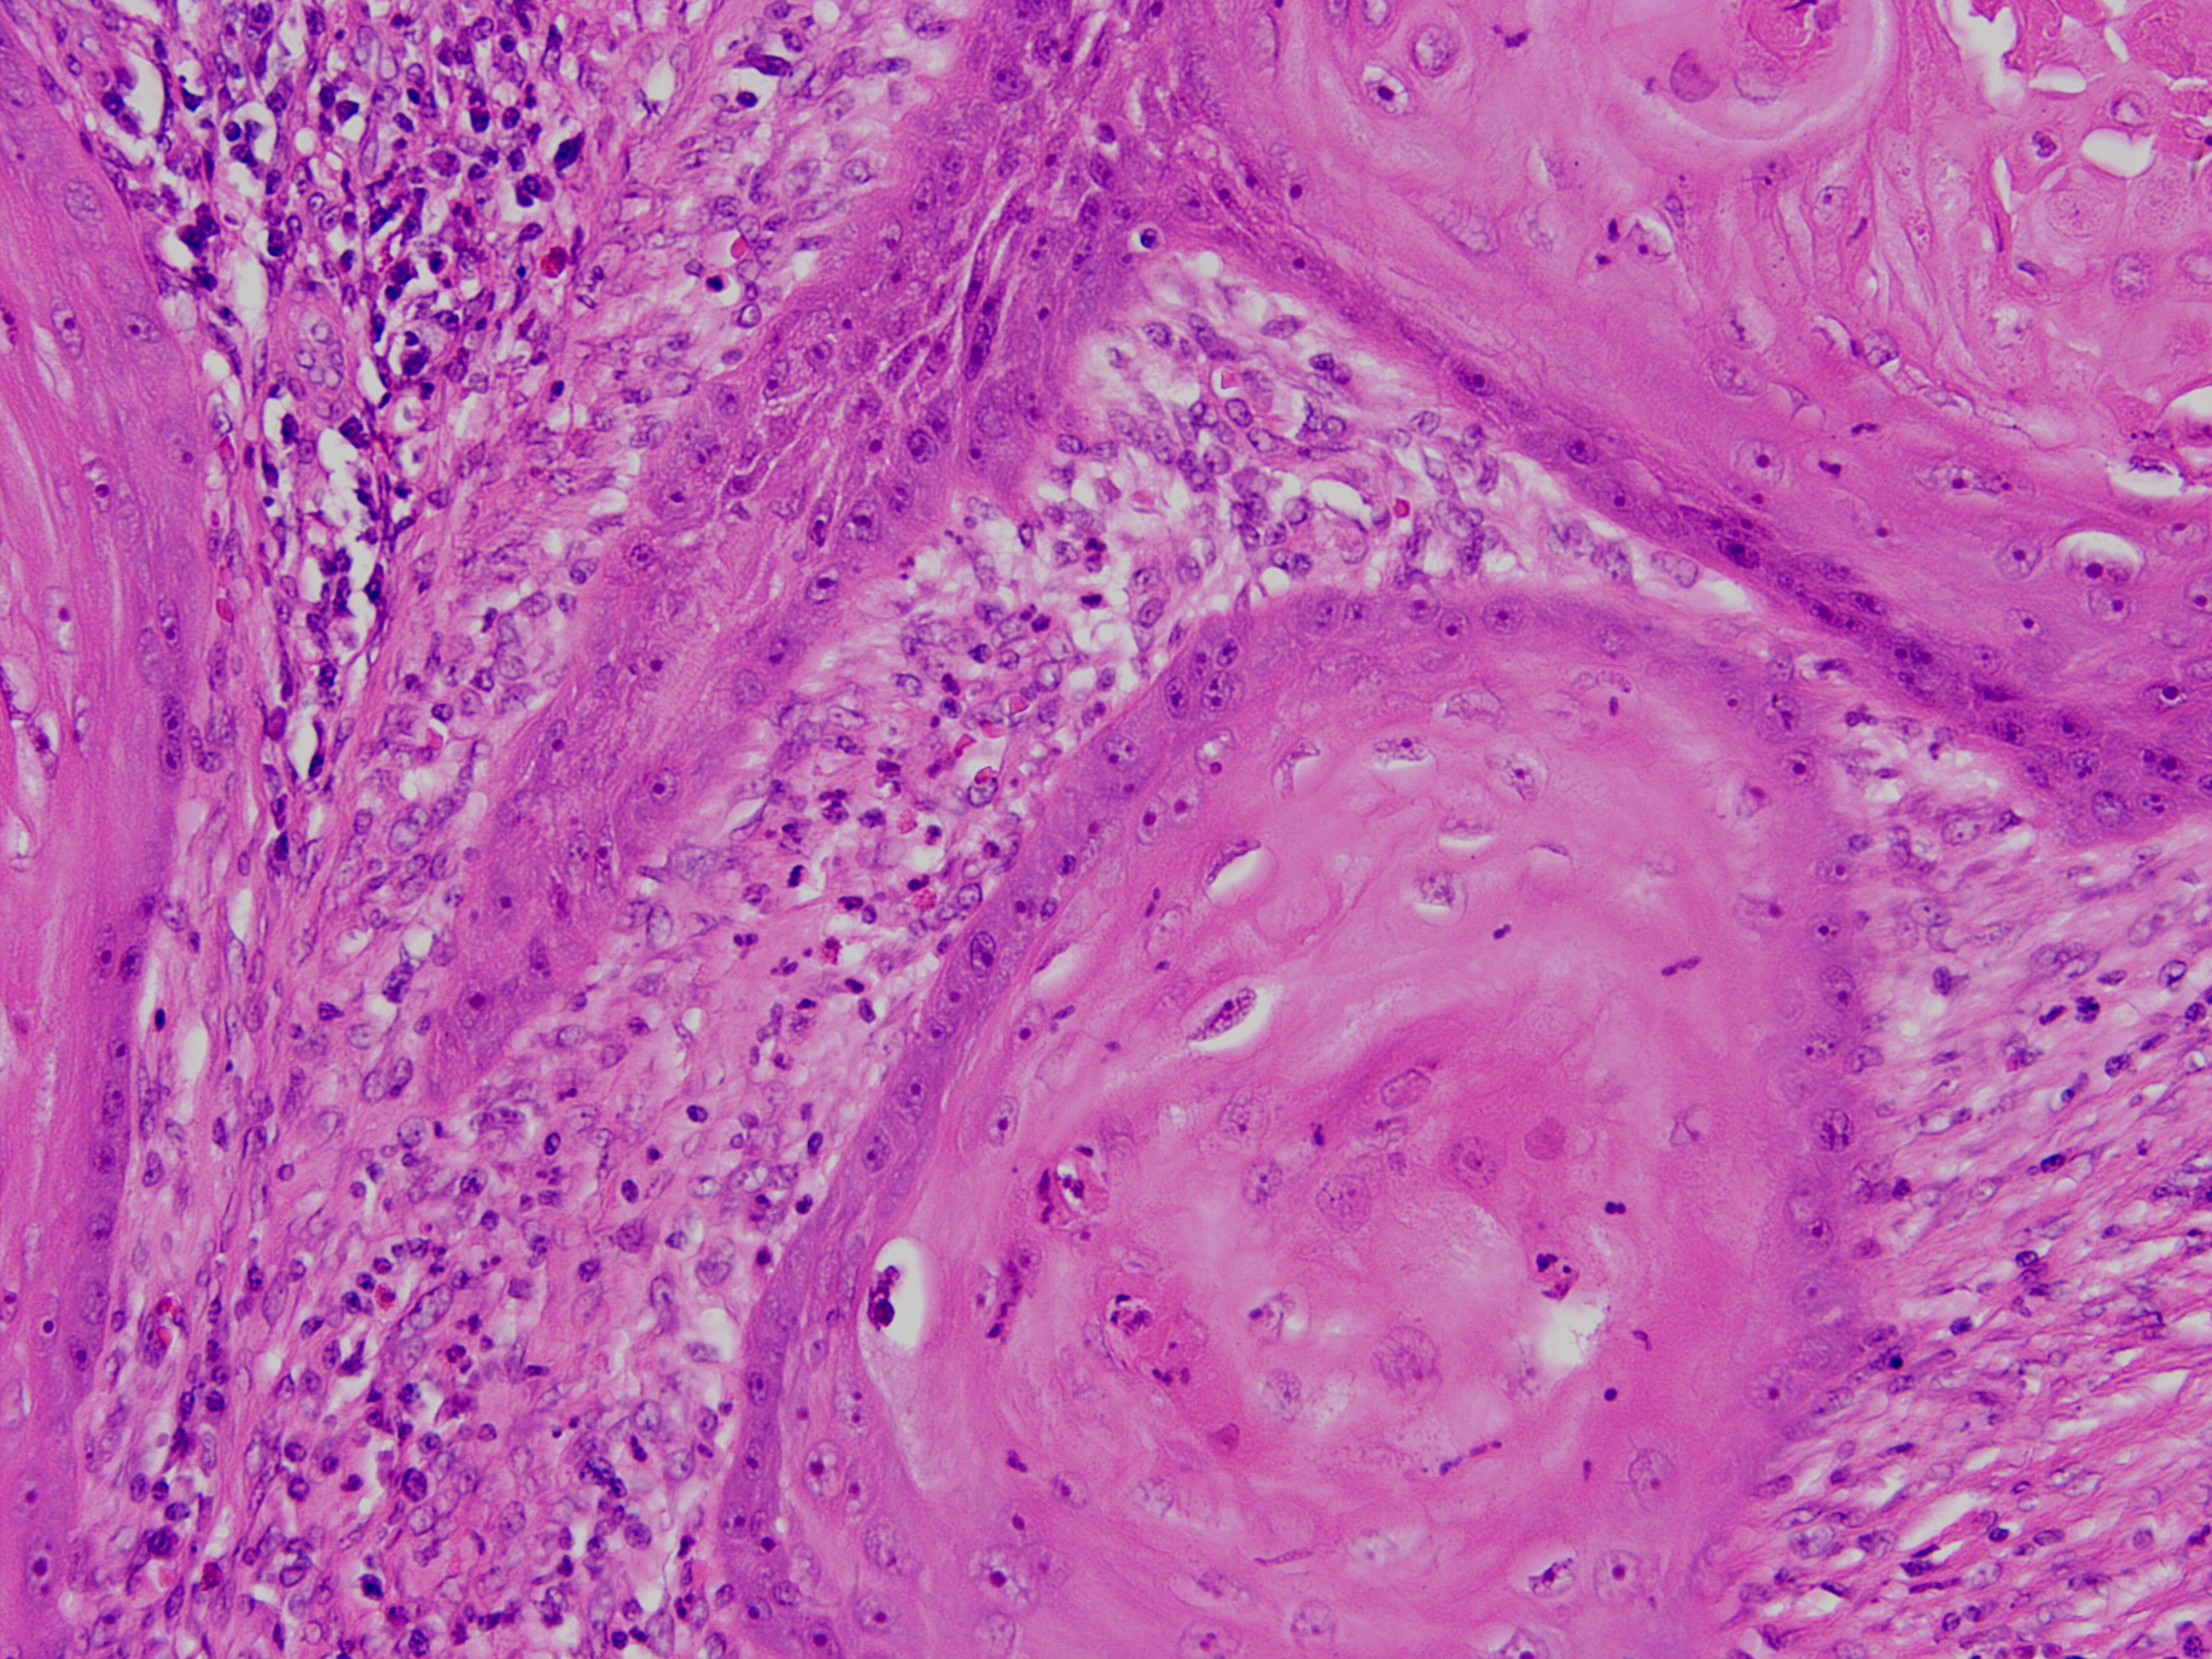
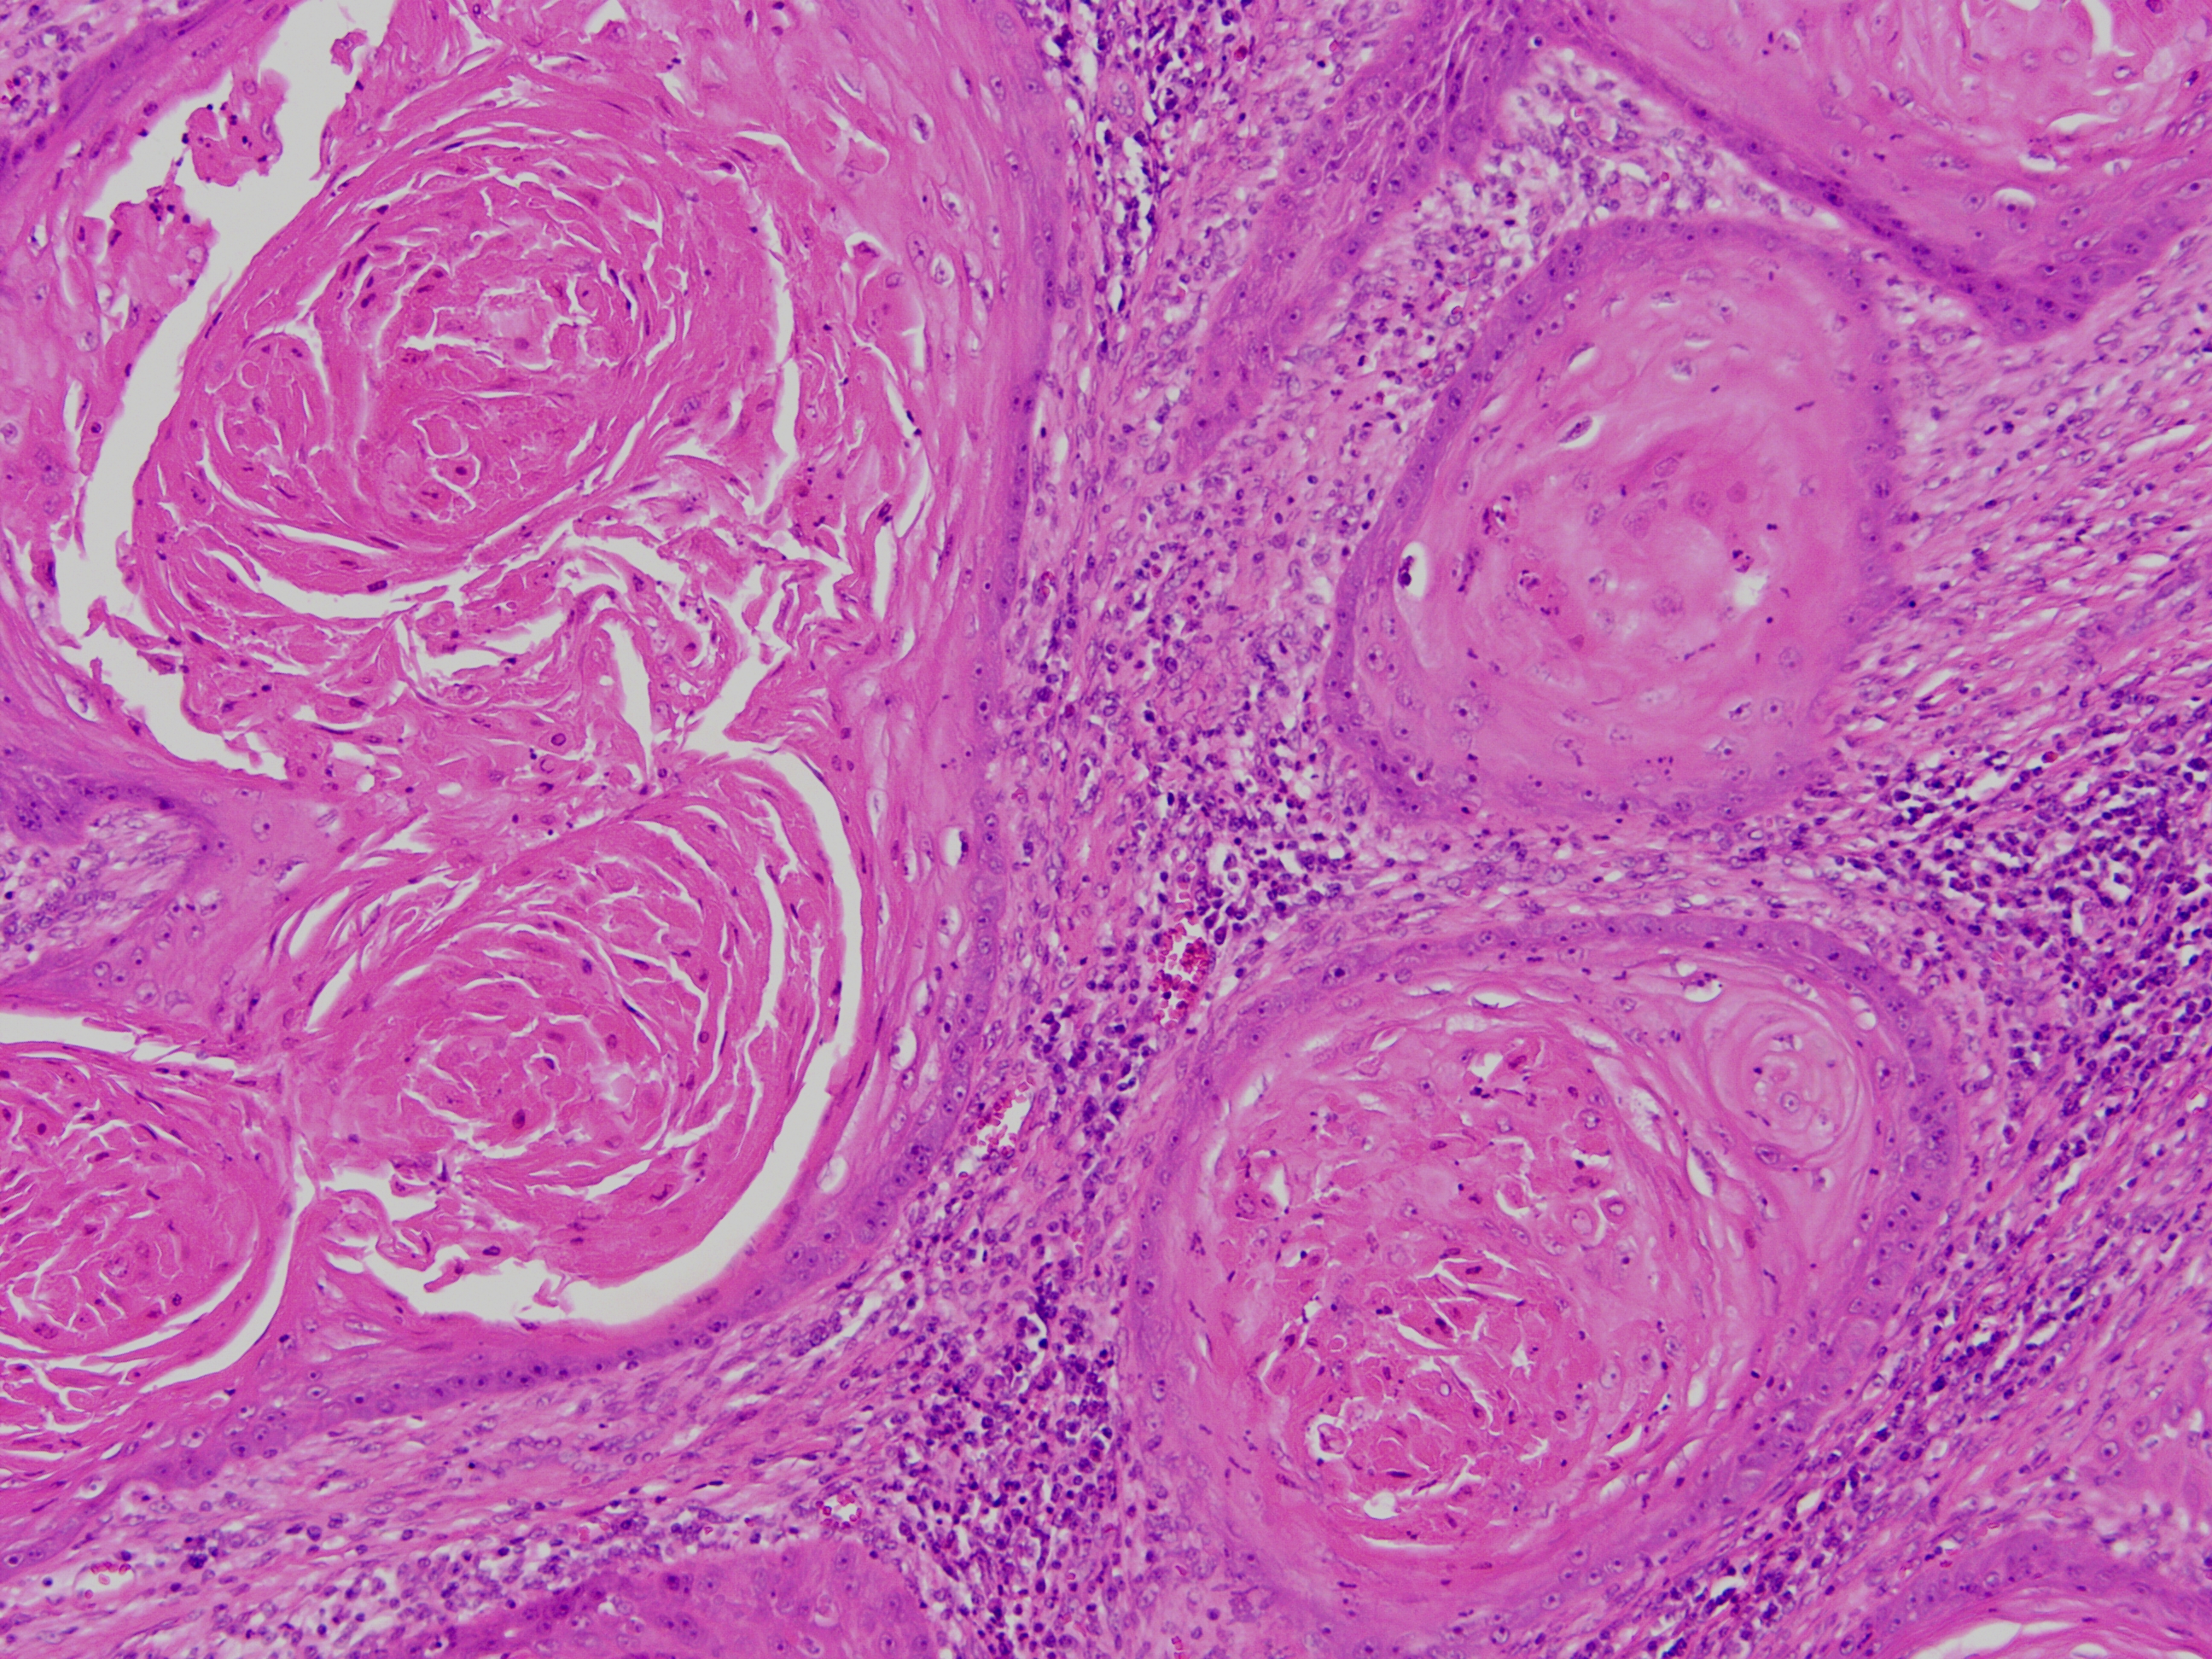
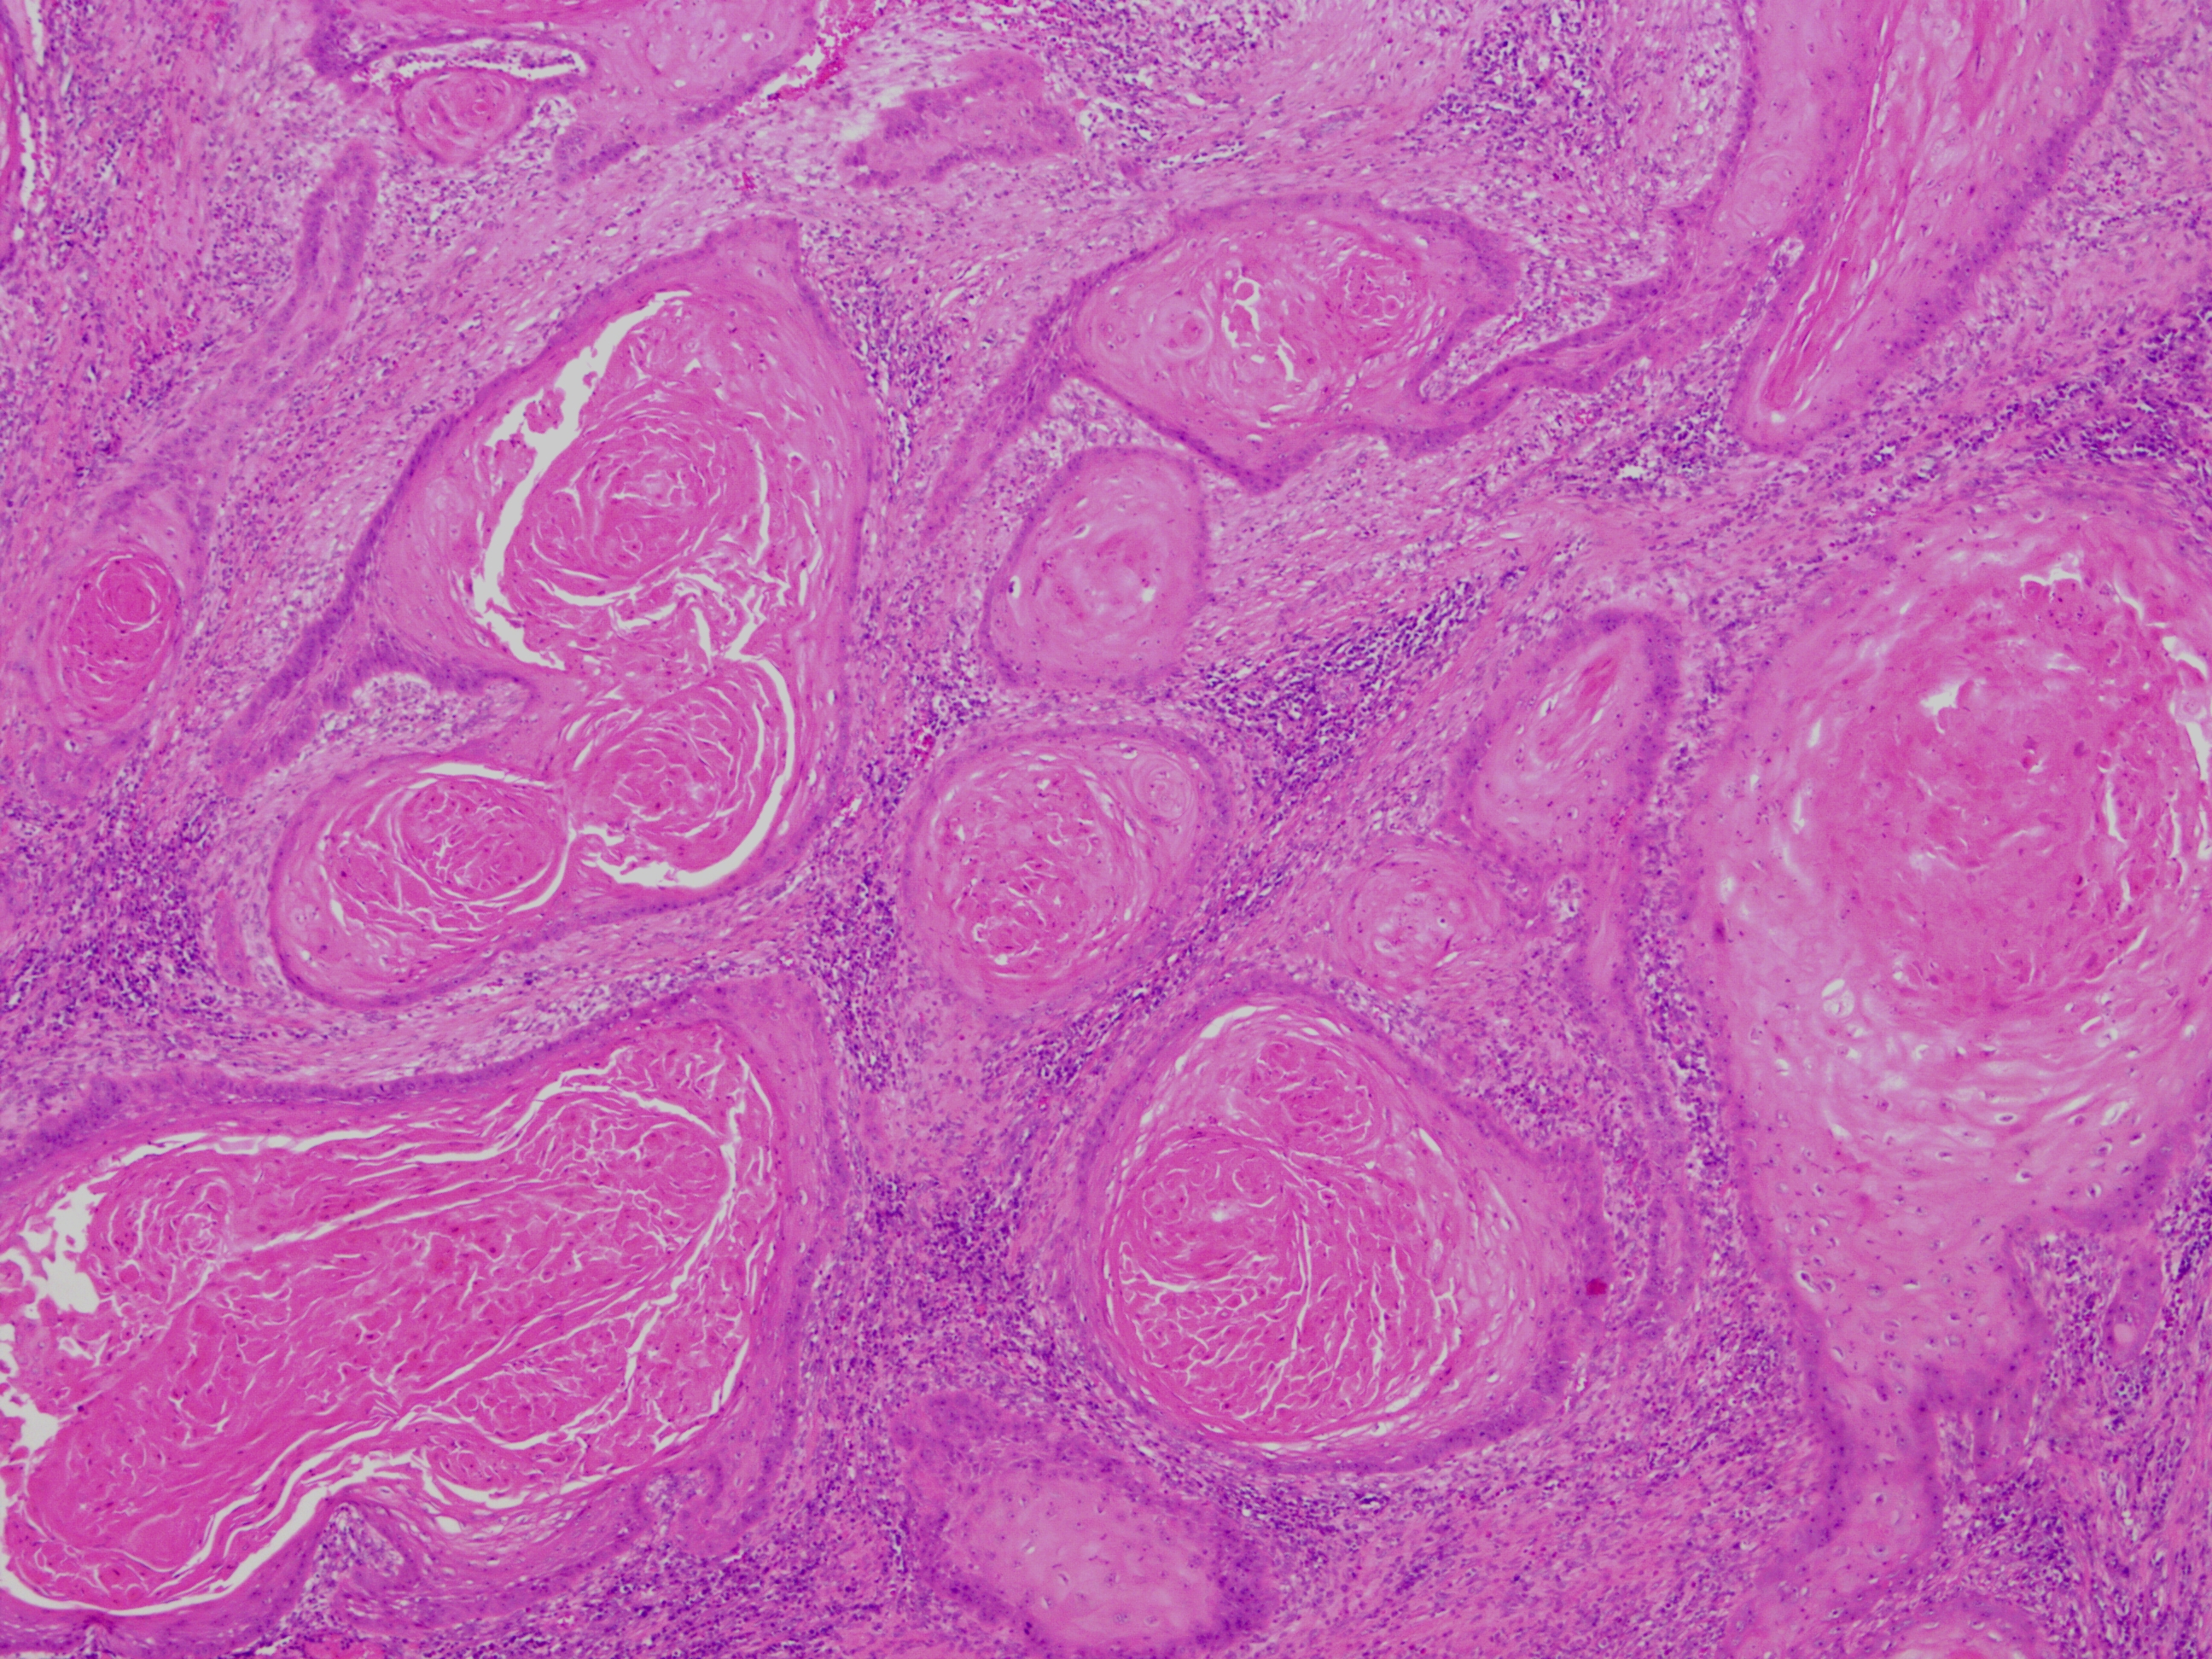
H&E section from the gingiva or jaw showing the lesion at original magnifications of x200, x100 and x40, in that order.
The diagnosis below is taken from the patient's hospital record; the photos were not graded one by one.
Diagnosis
Squamous cell carcinoma (SCC), well differentiated.